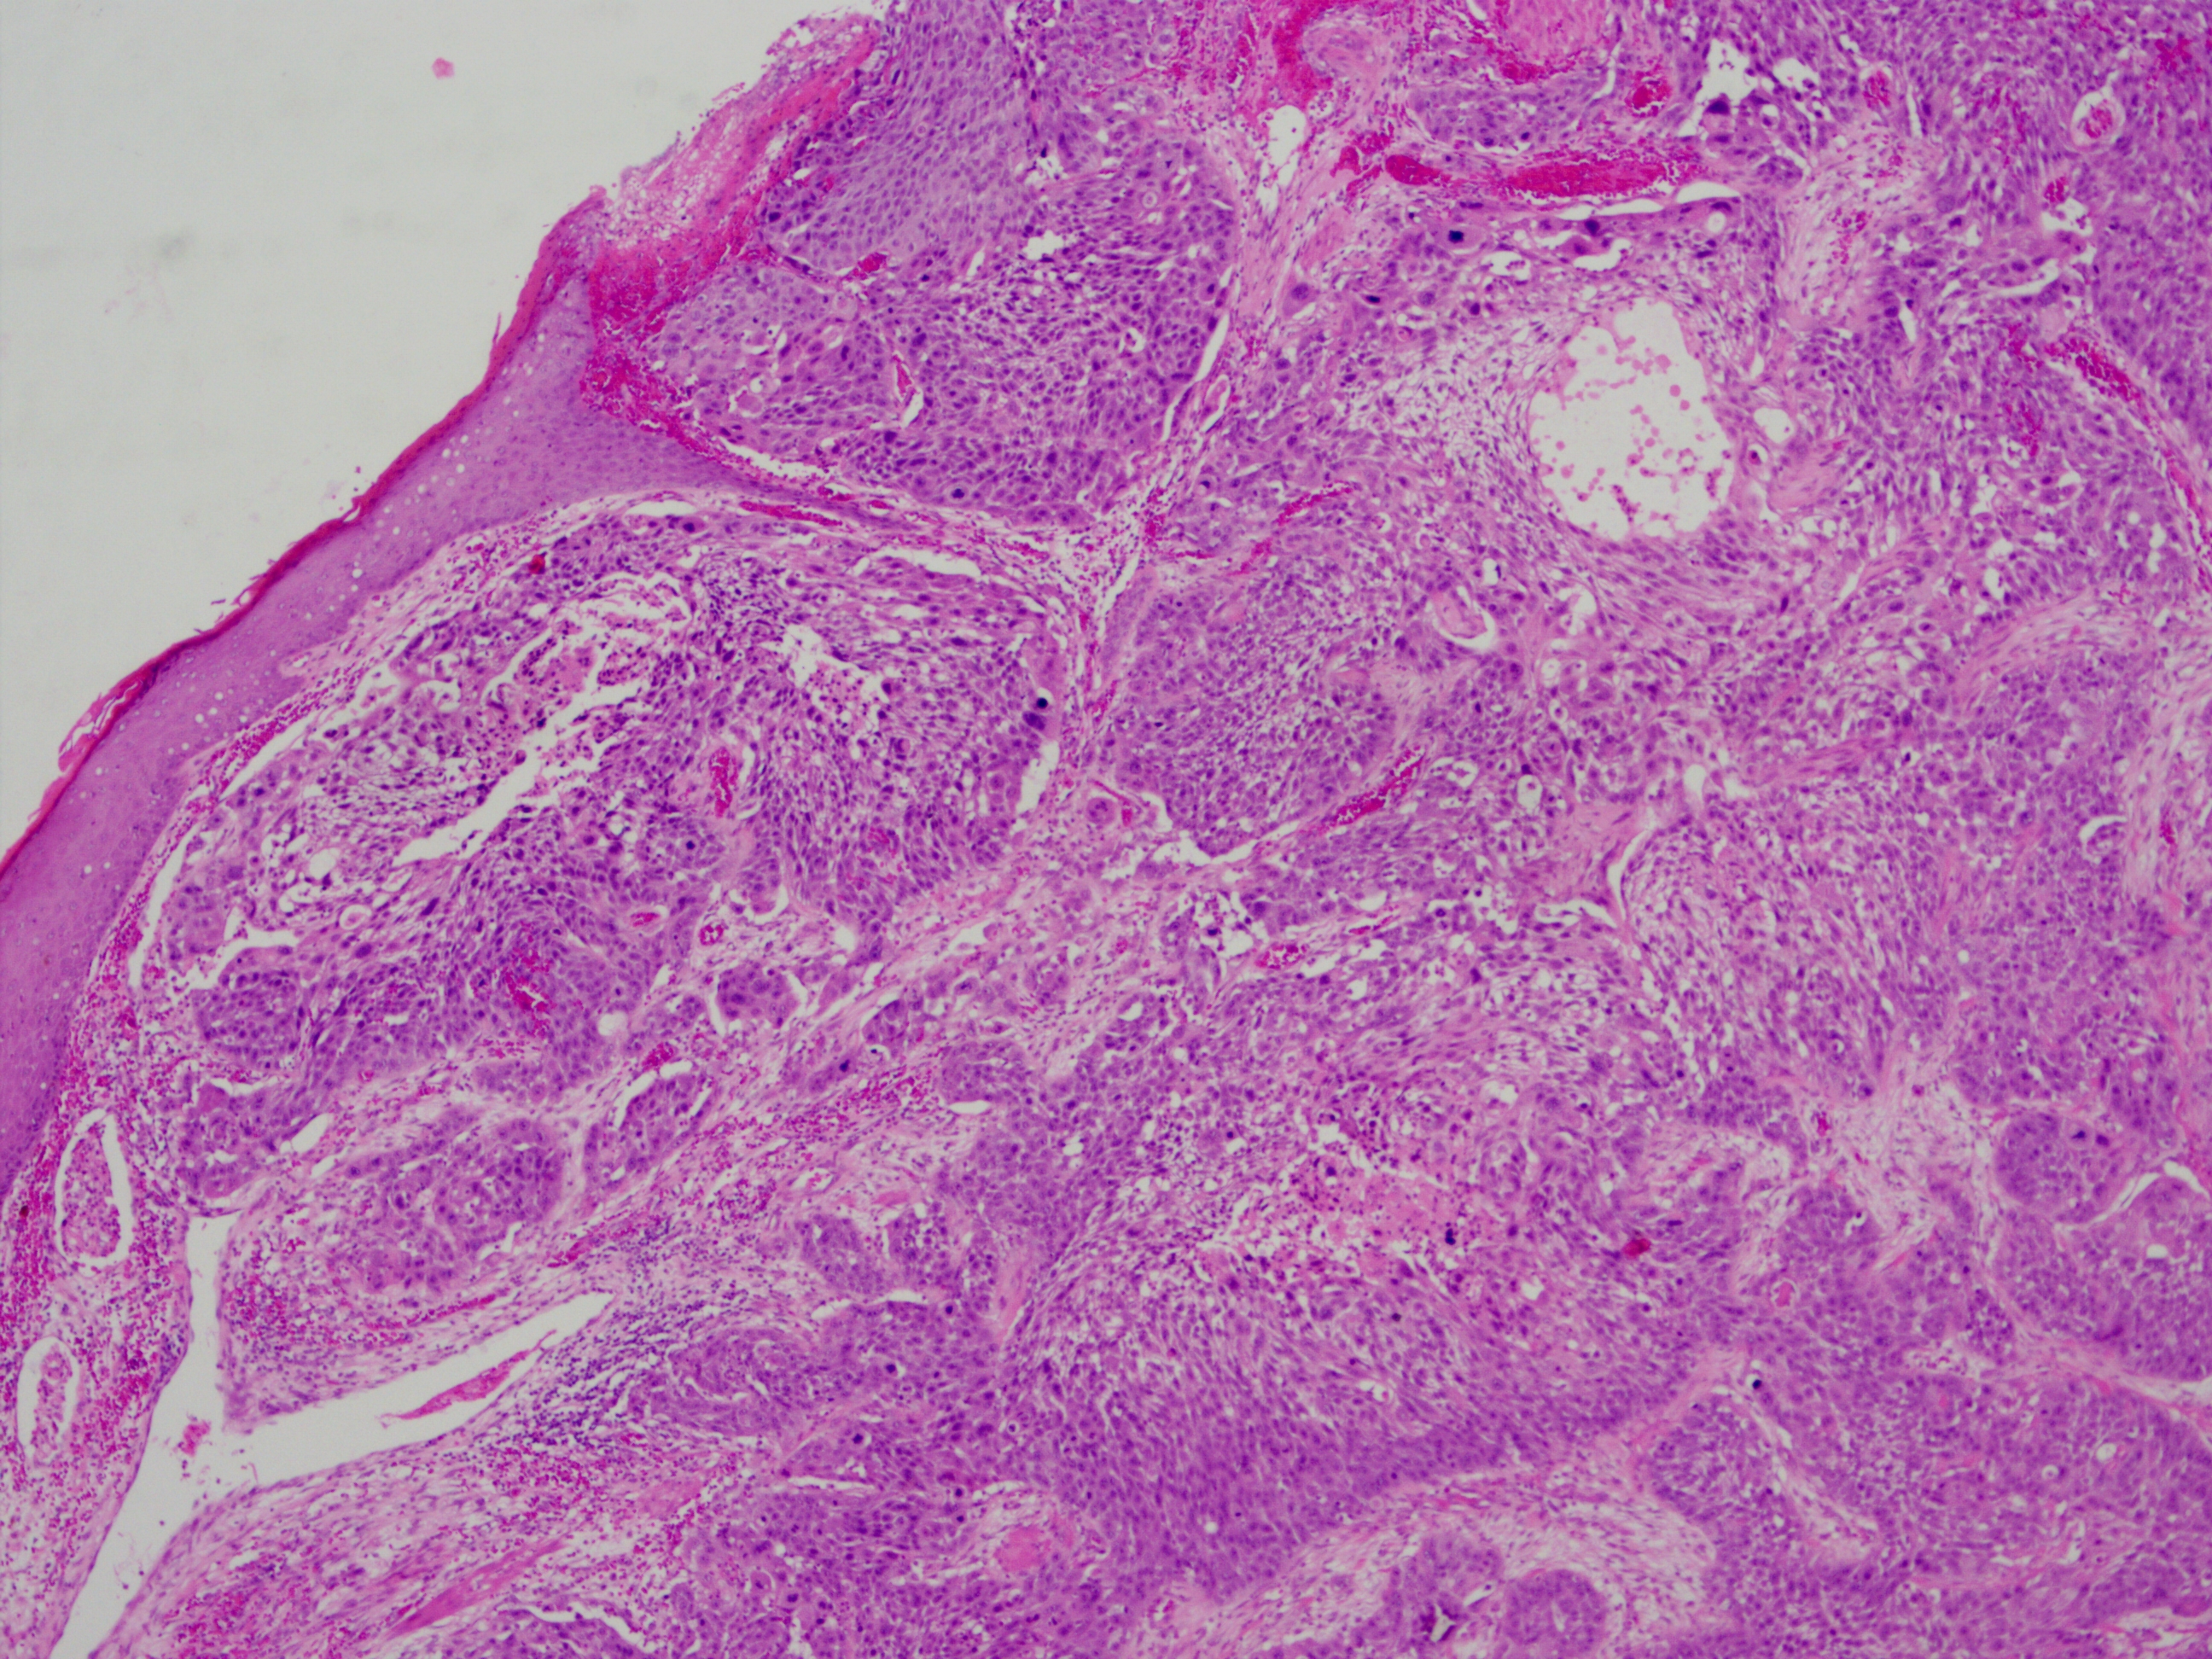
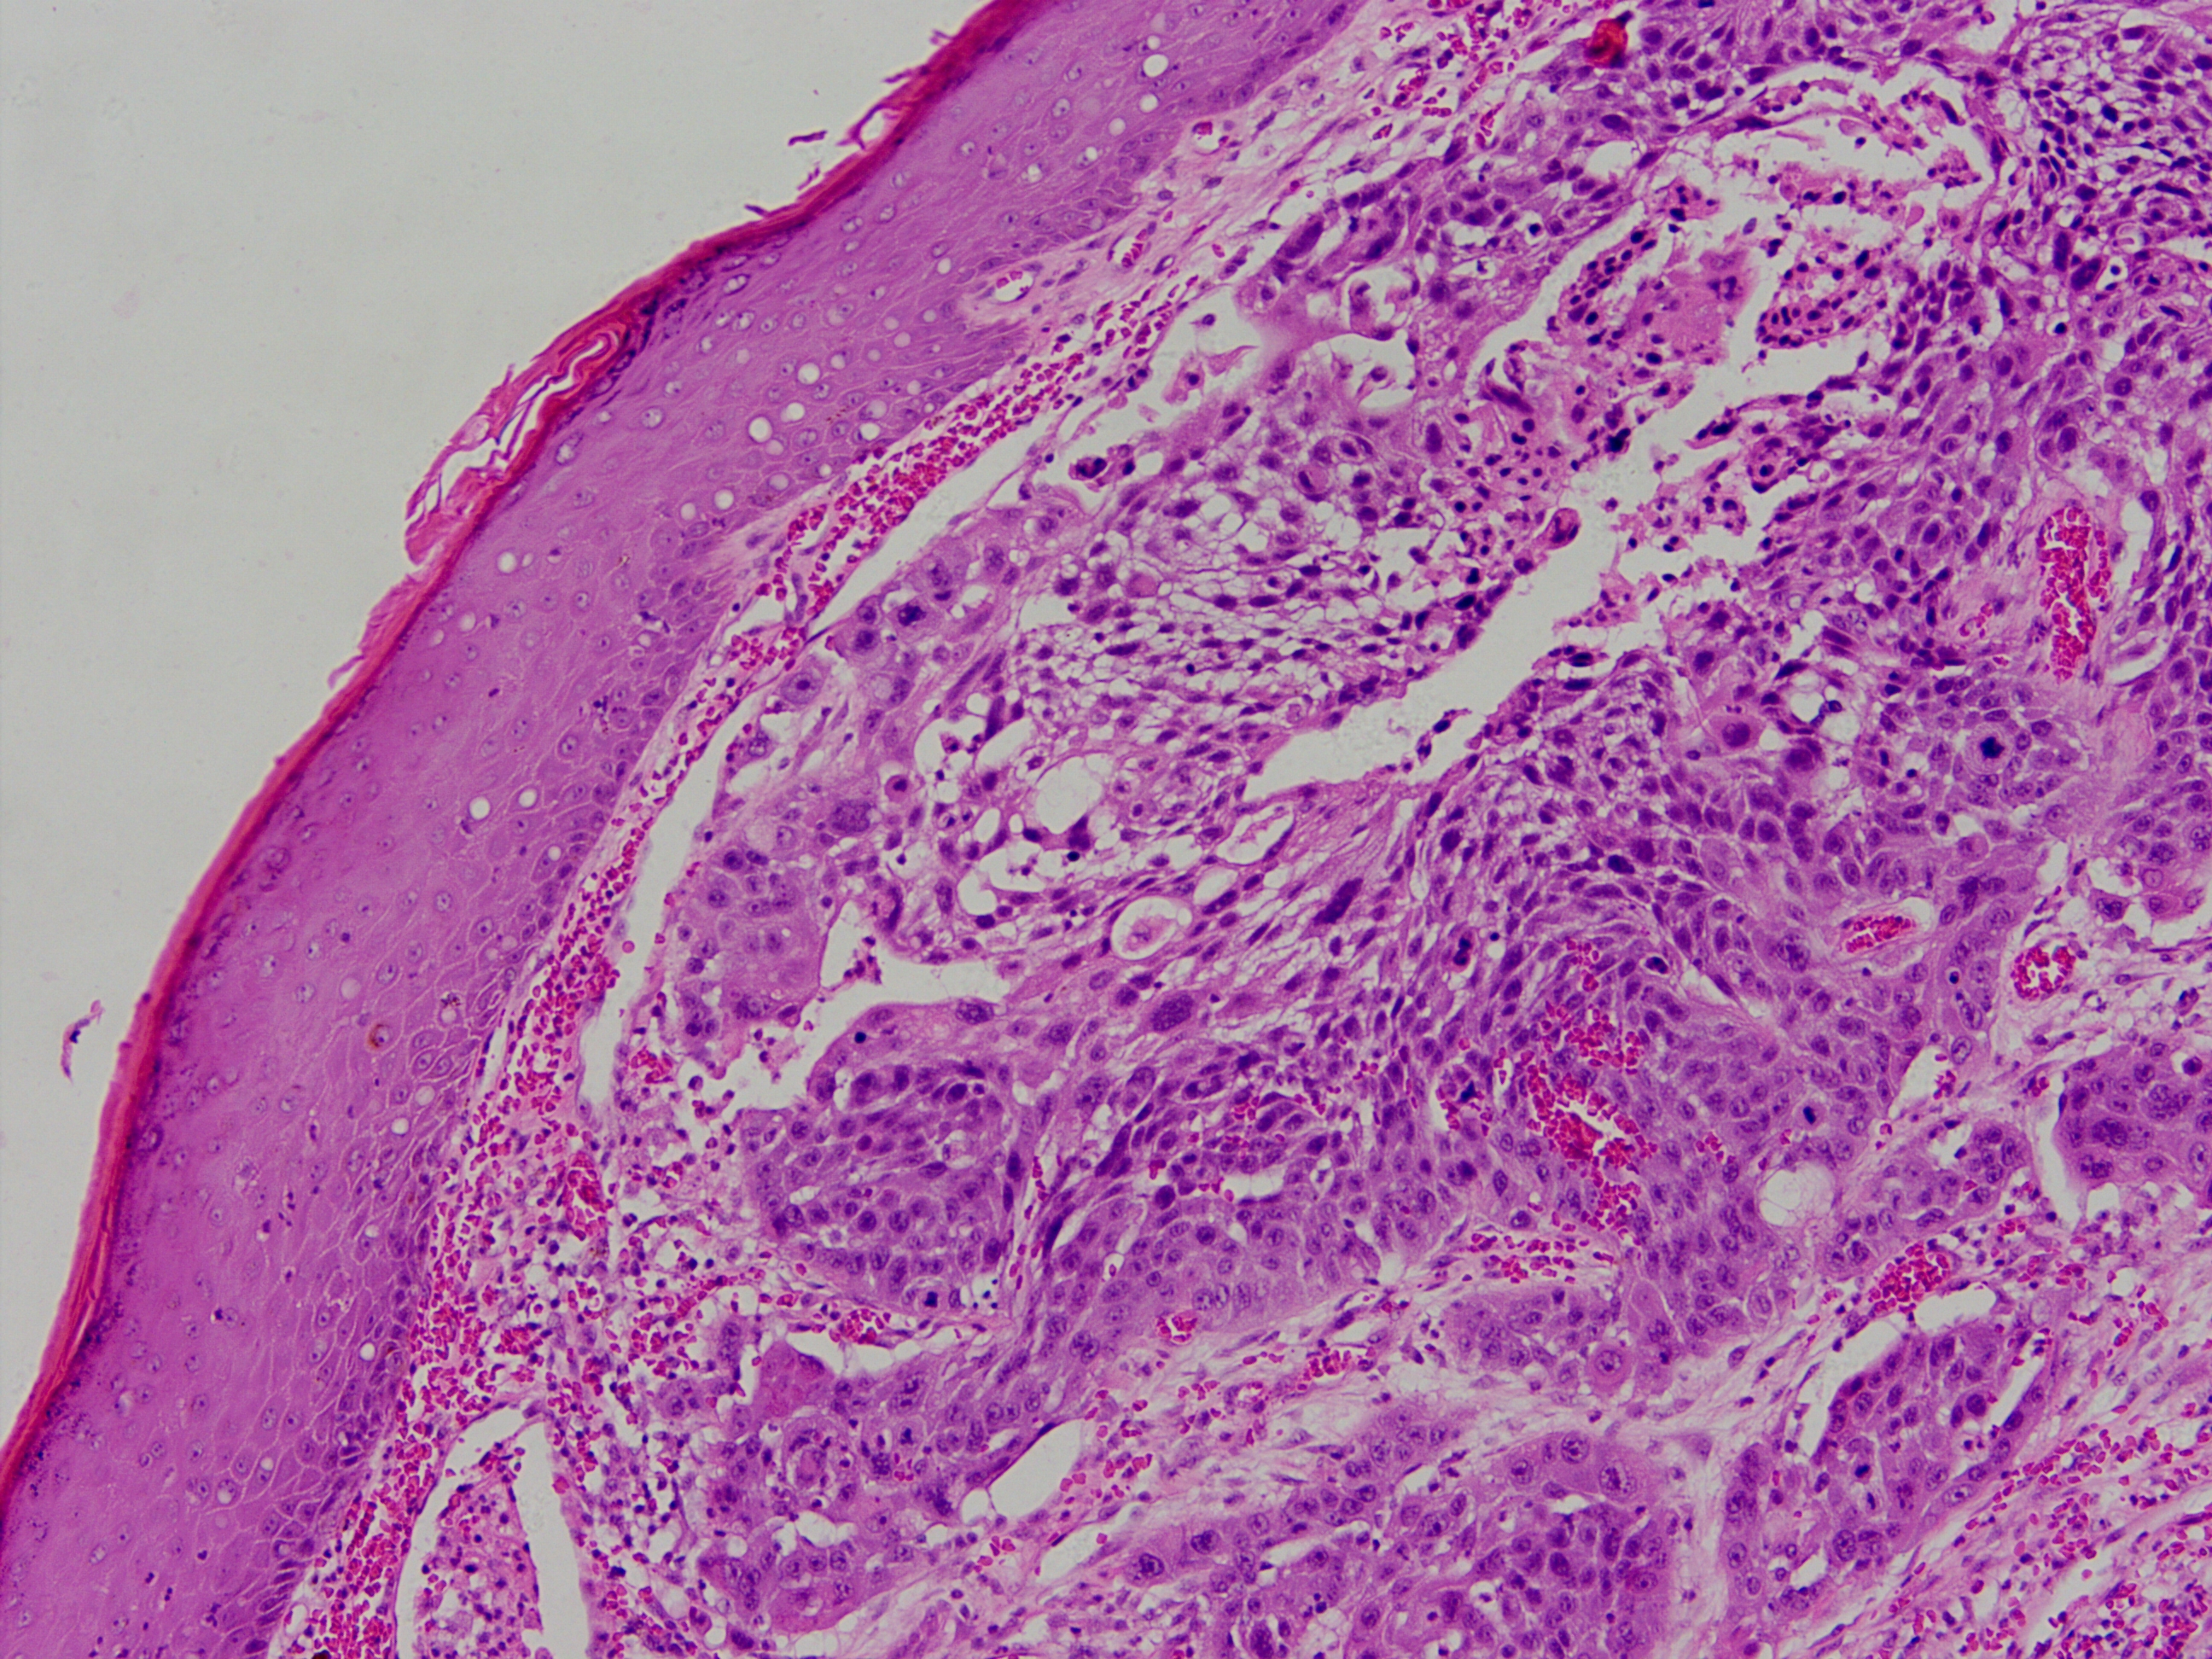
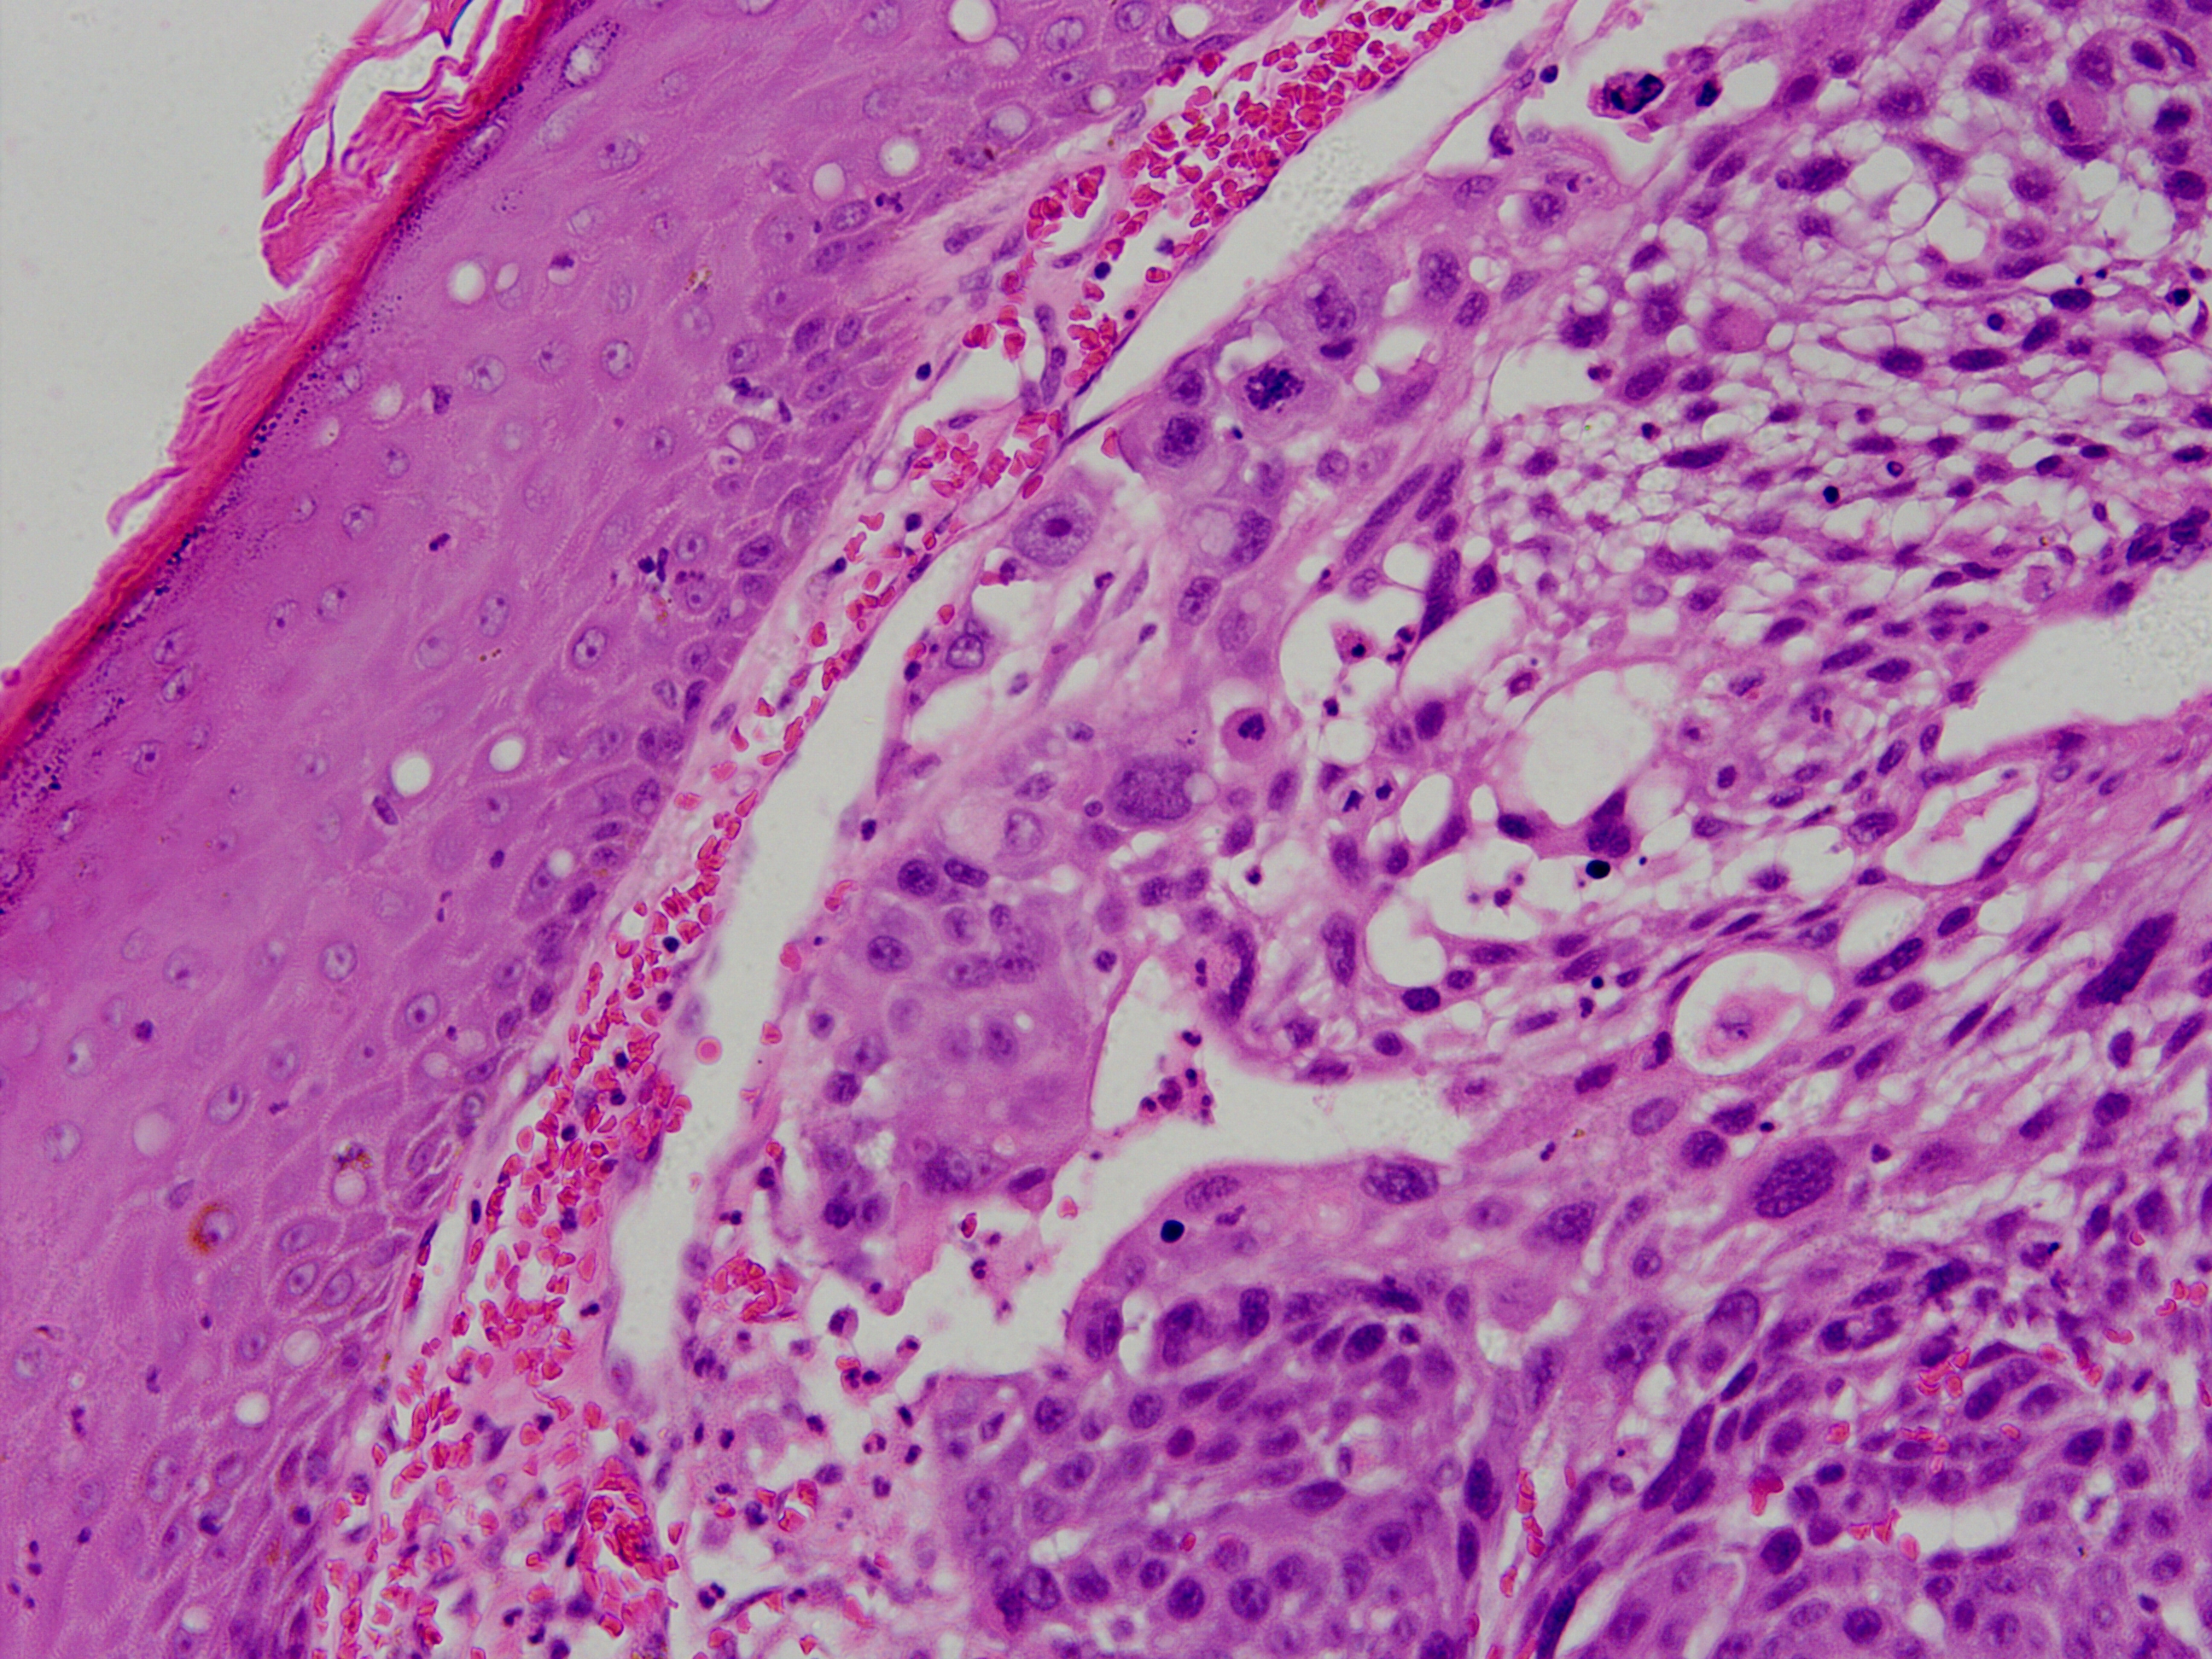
Paraffin section from the mouth or throat, H&E: three views of one area from the tumor at total magnifications of 40×, 100× and 200×, in that order.
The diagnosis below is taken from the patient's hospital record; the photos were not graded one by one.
{"diagnosis": "squamous cell carcinoma", "differentiation": "poorly differentiated"}